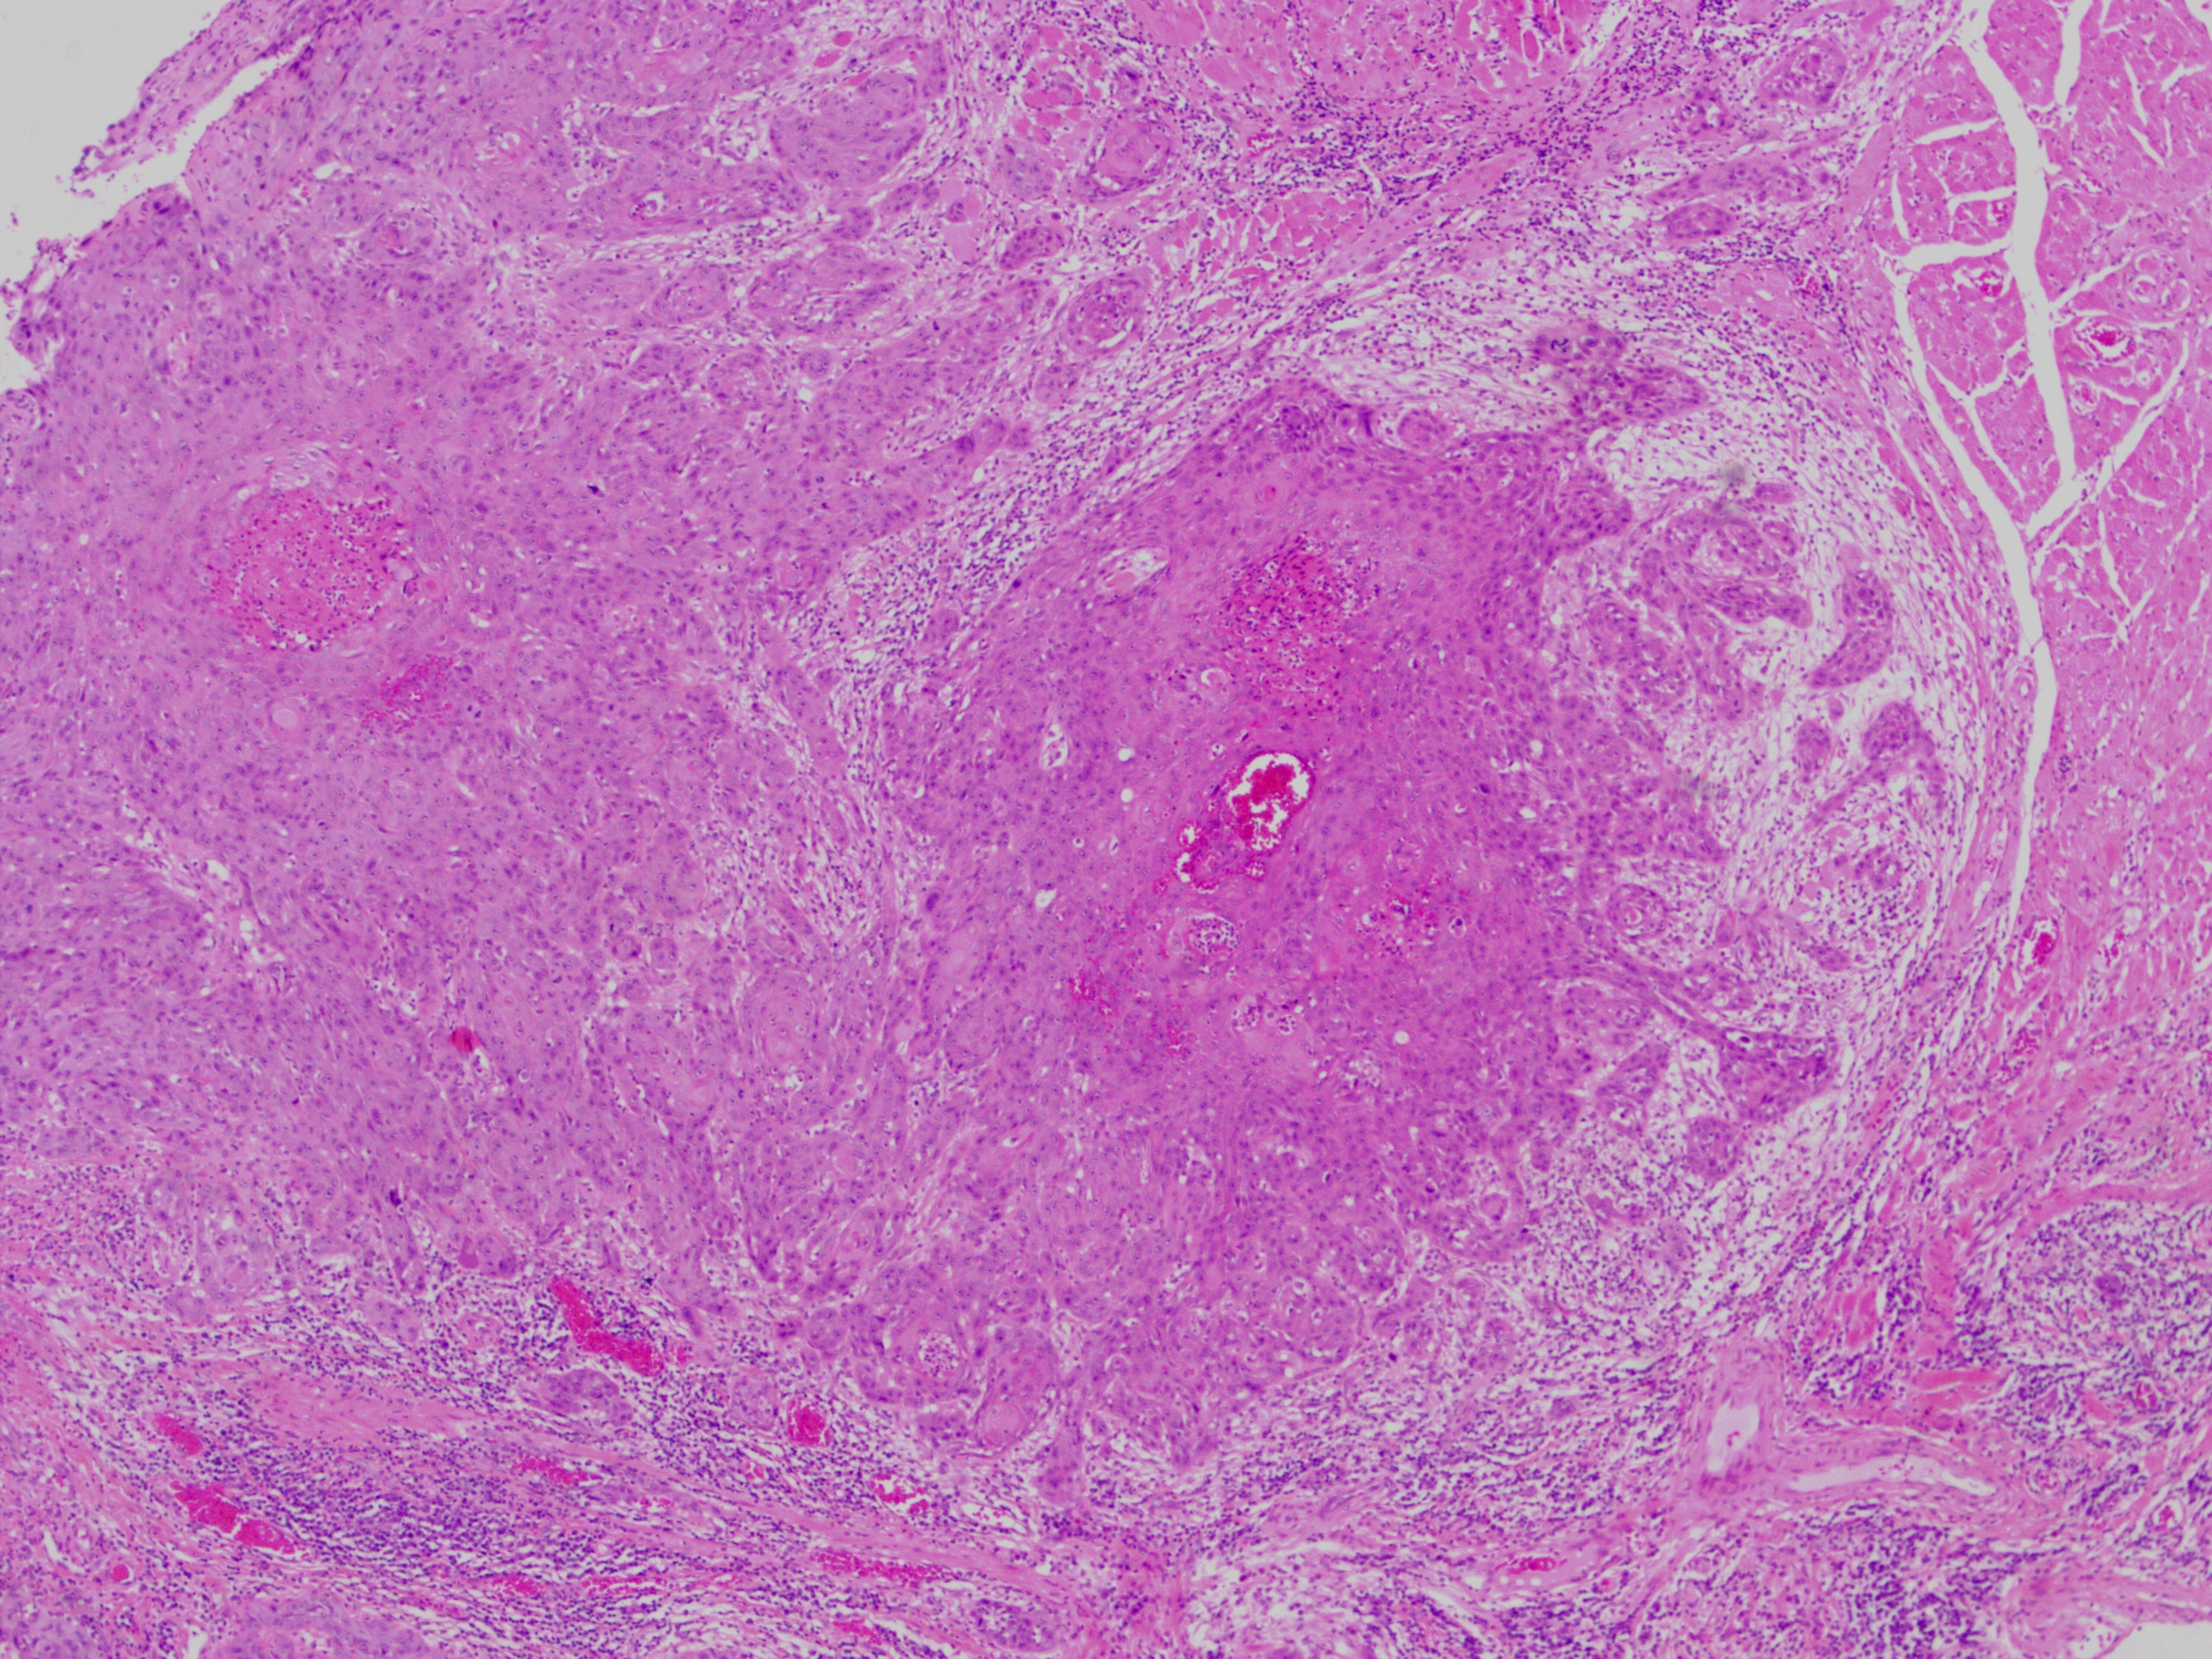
Above: total magnification 40×.
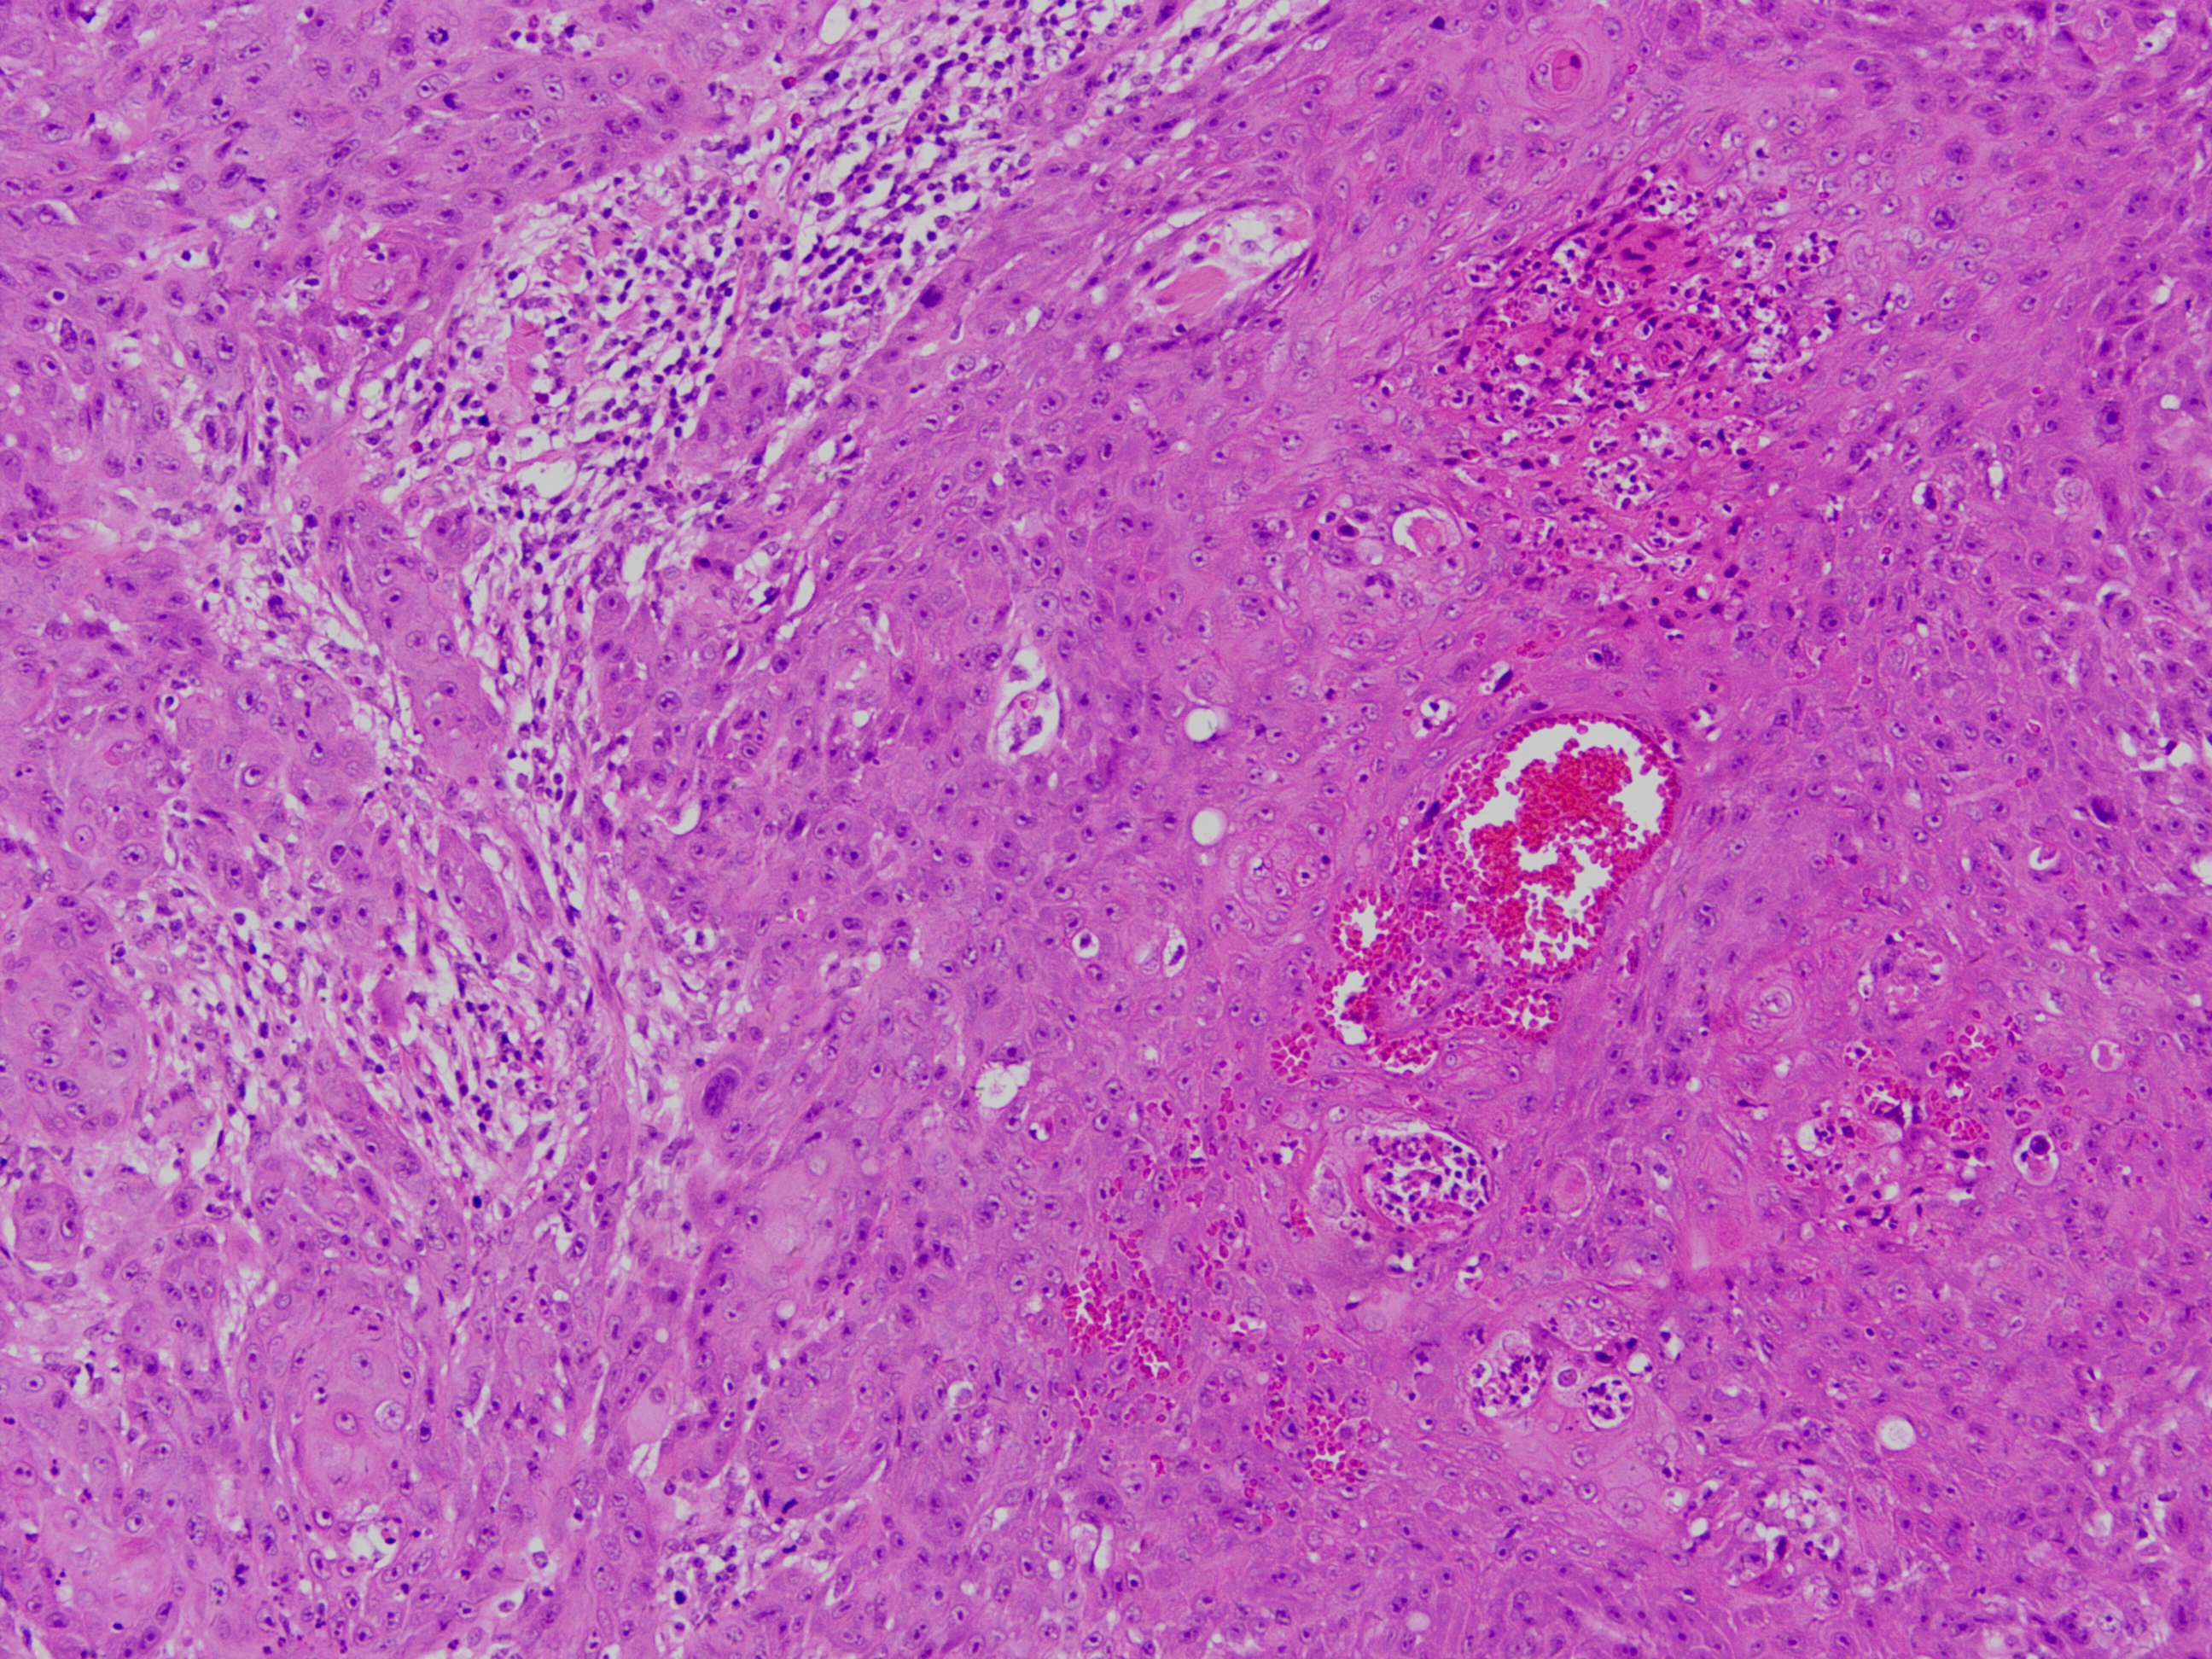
Above: total magnification 100×.
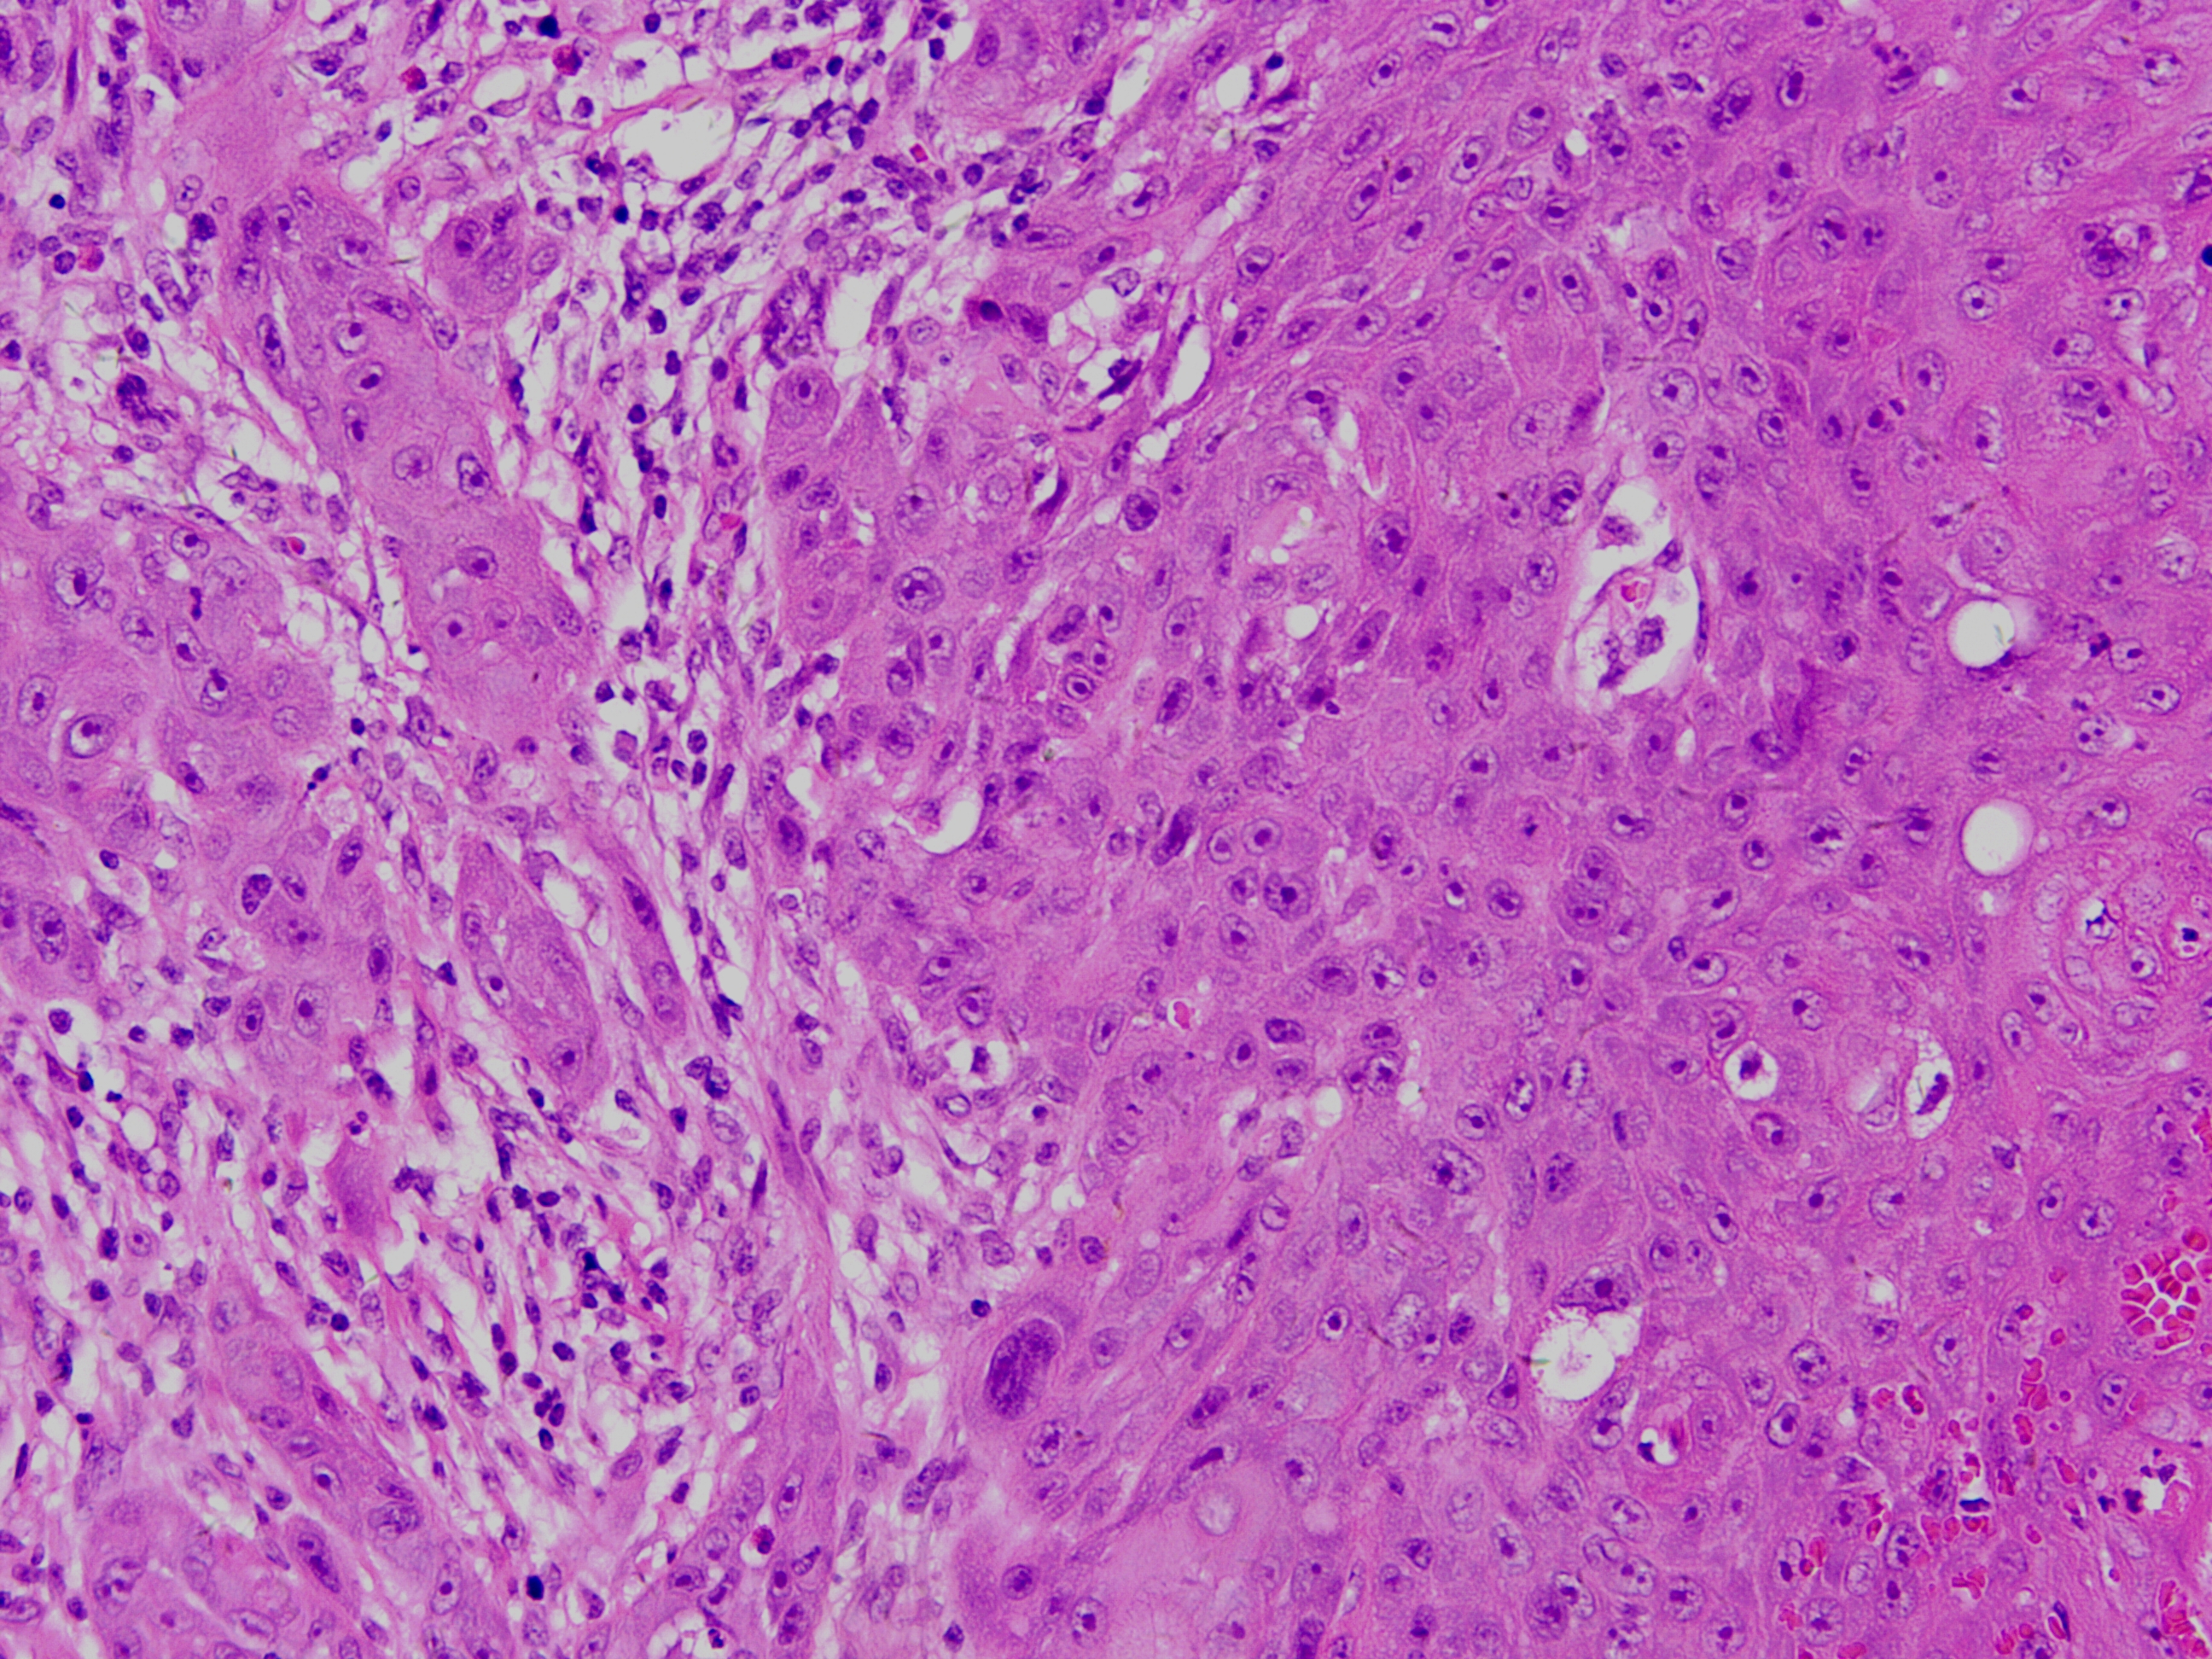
Above: total magnification 200×.
Paraffin section from the tongue, H&E: three microscope photos from the core of the tumor.
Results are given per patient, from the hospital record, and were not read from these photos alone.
The recorded diagnosis is oral squamous cell carcinoma, moderately differentiated. There is no record of vascular invasion, perineural invasion (PNI) or regional lymph node metastasis. The record gives the surgical margin as clear of tumor.